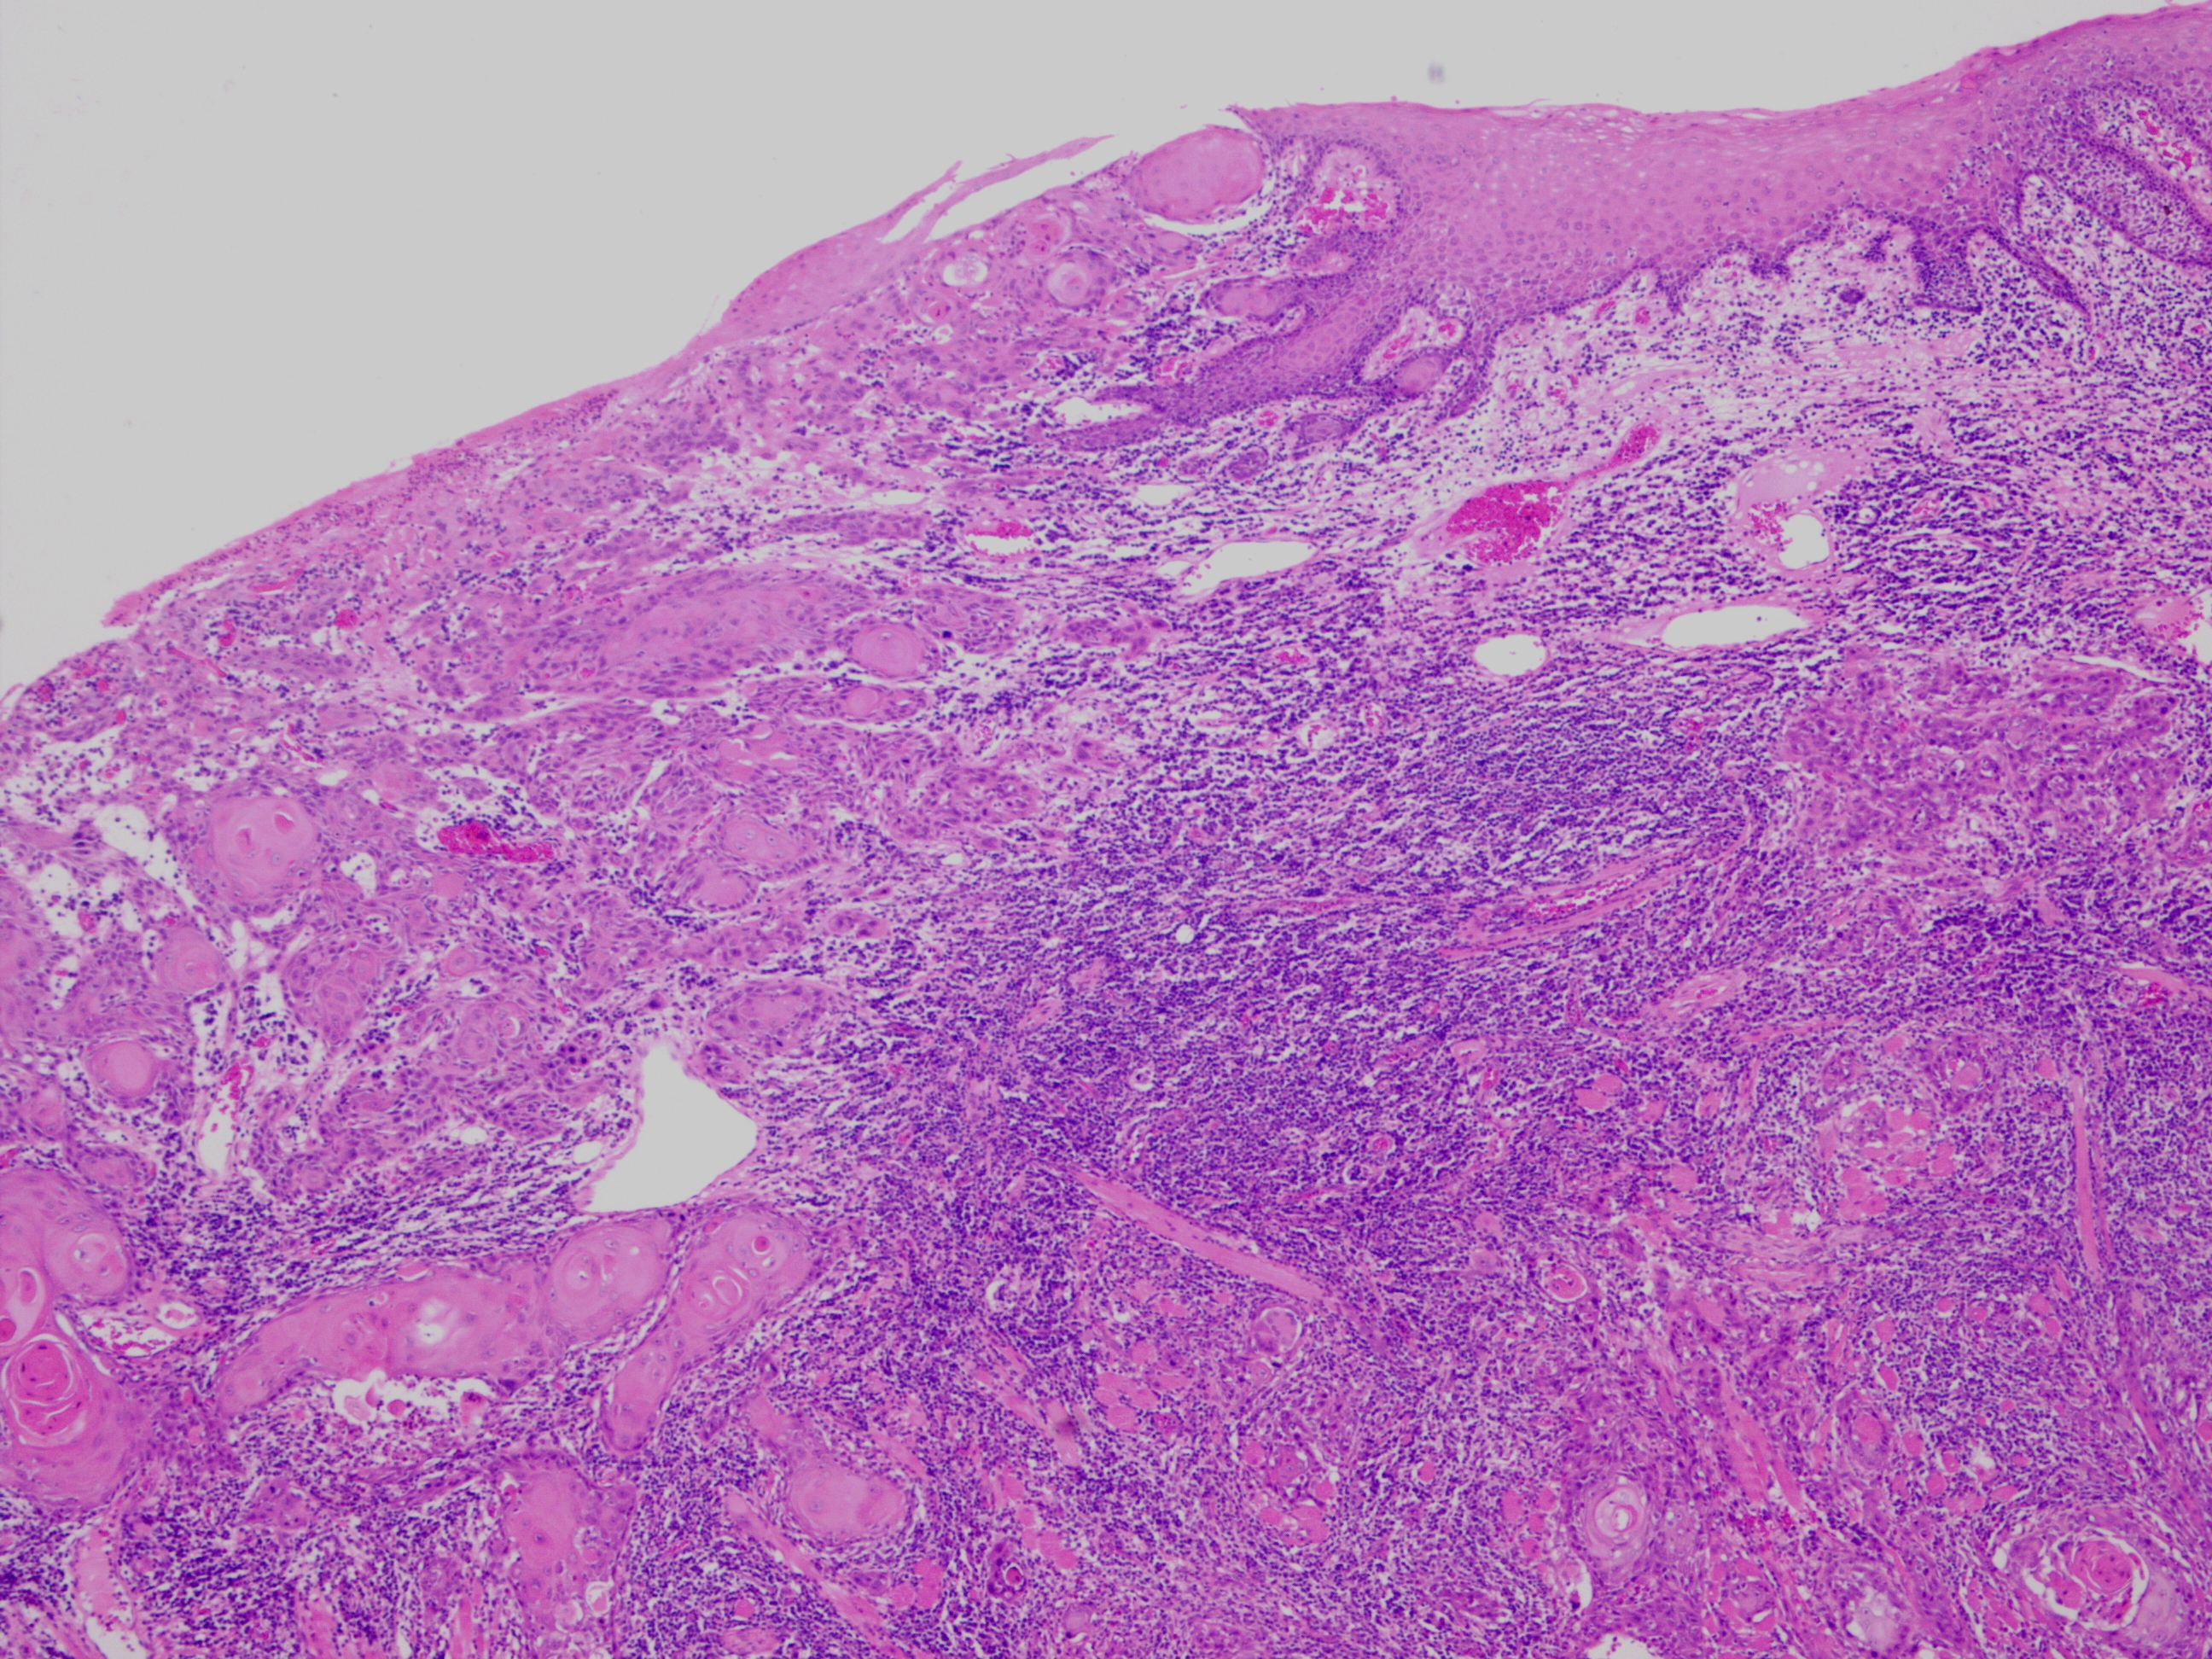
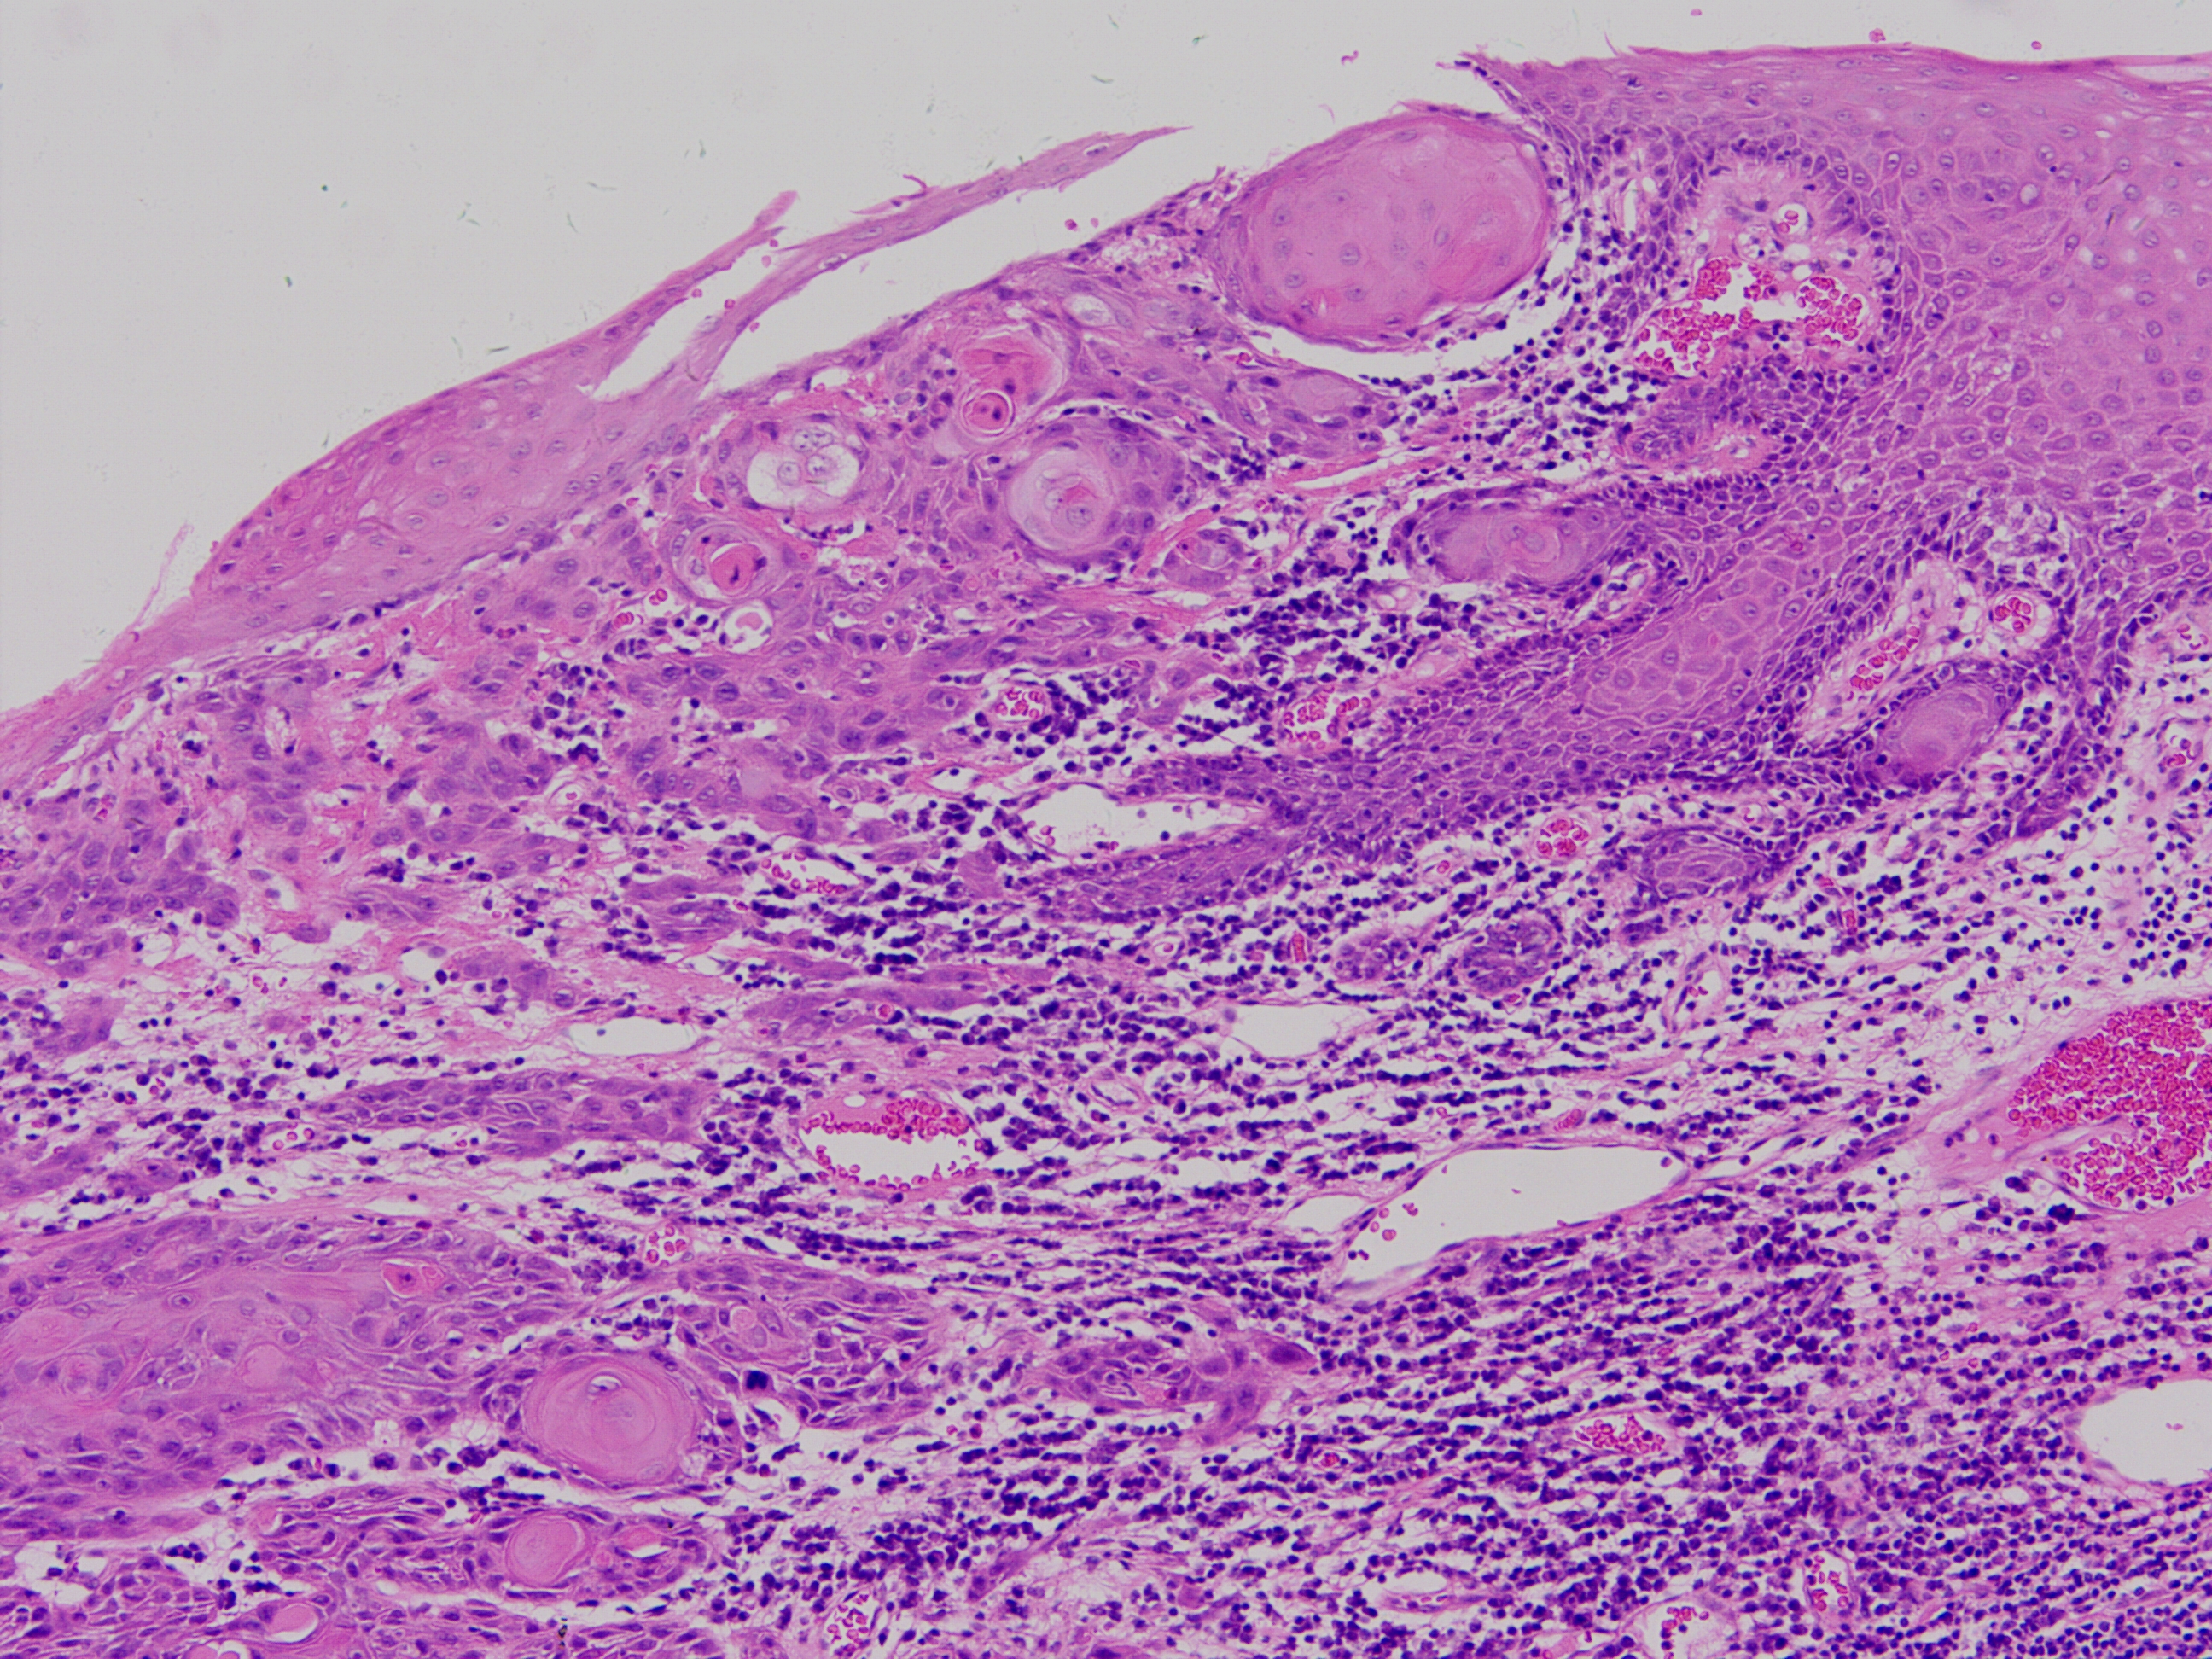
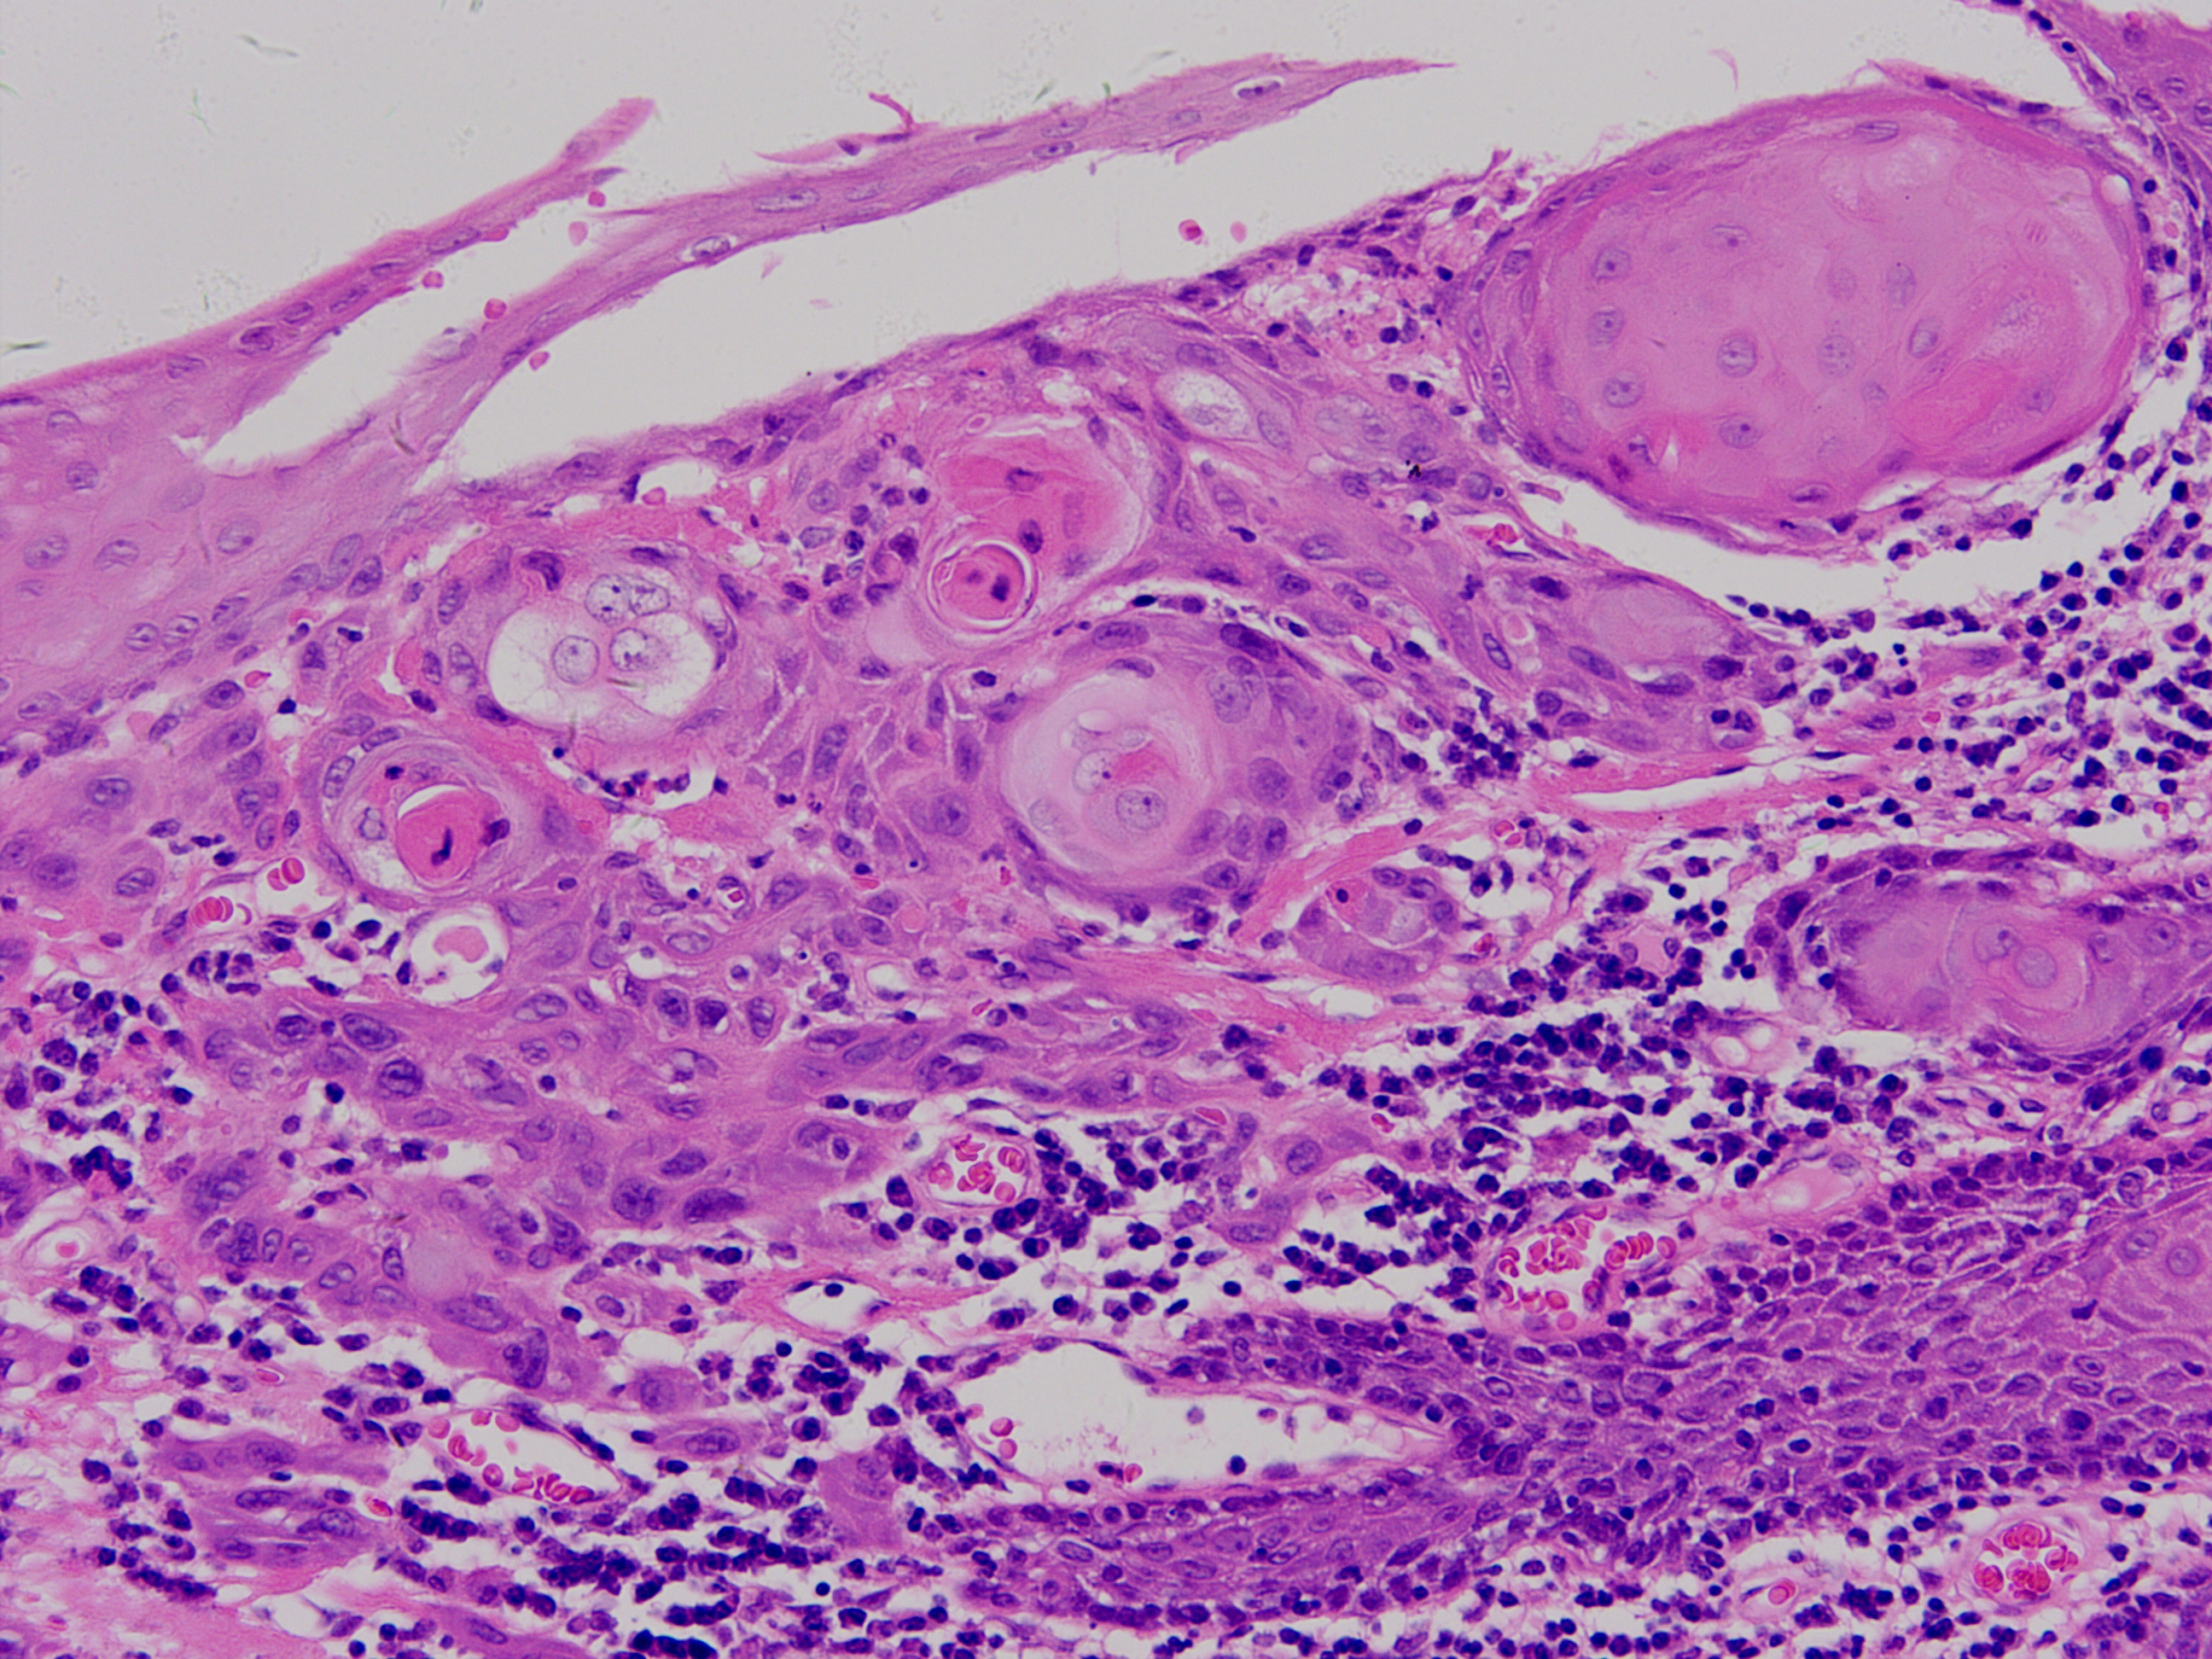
H&E section from the tongue showing the tumor at original magnifications of x40, x100 and x200, in that order.
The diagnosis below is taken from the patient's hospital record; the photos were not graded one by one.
Pathology gave a diagnosis of squamous cell carcinoma, moderately differentiated.